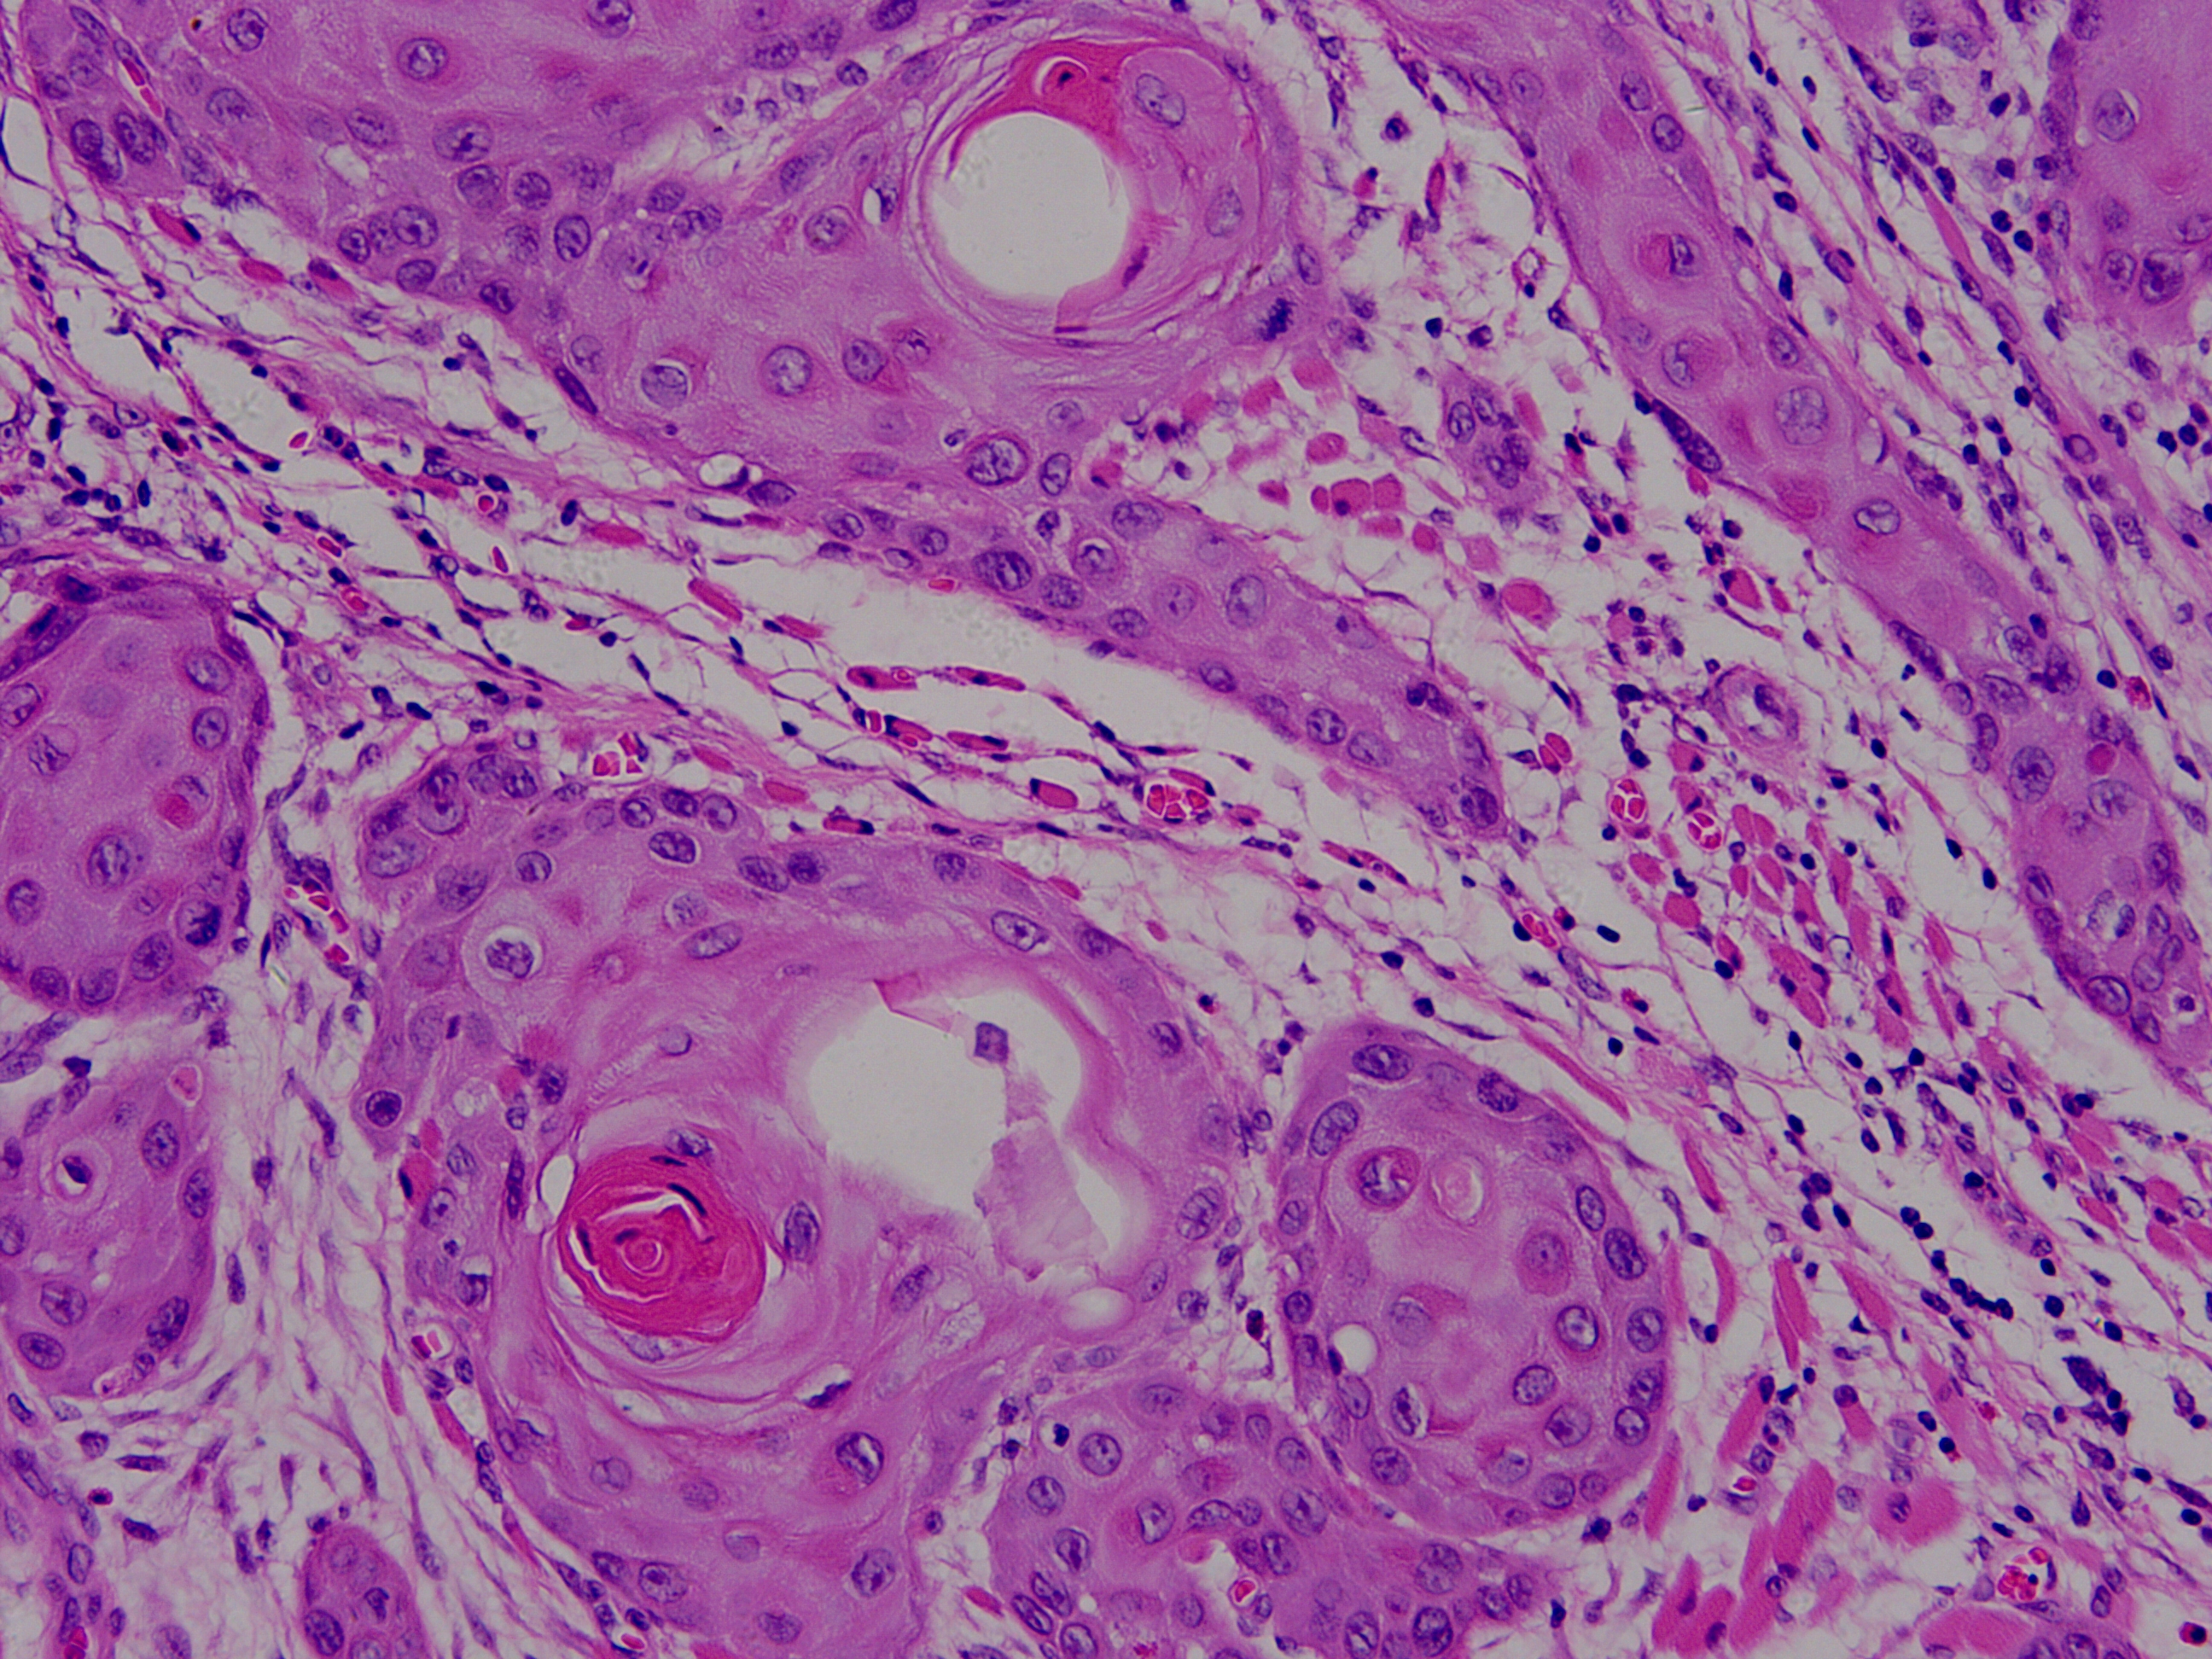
(H&E, 20x objective)
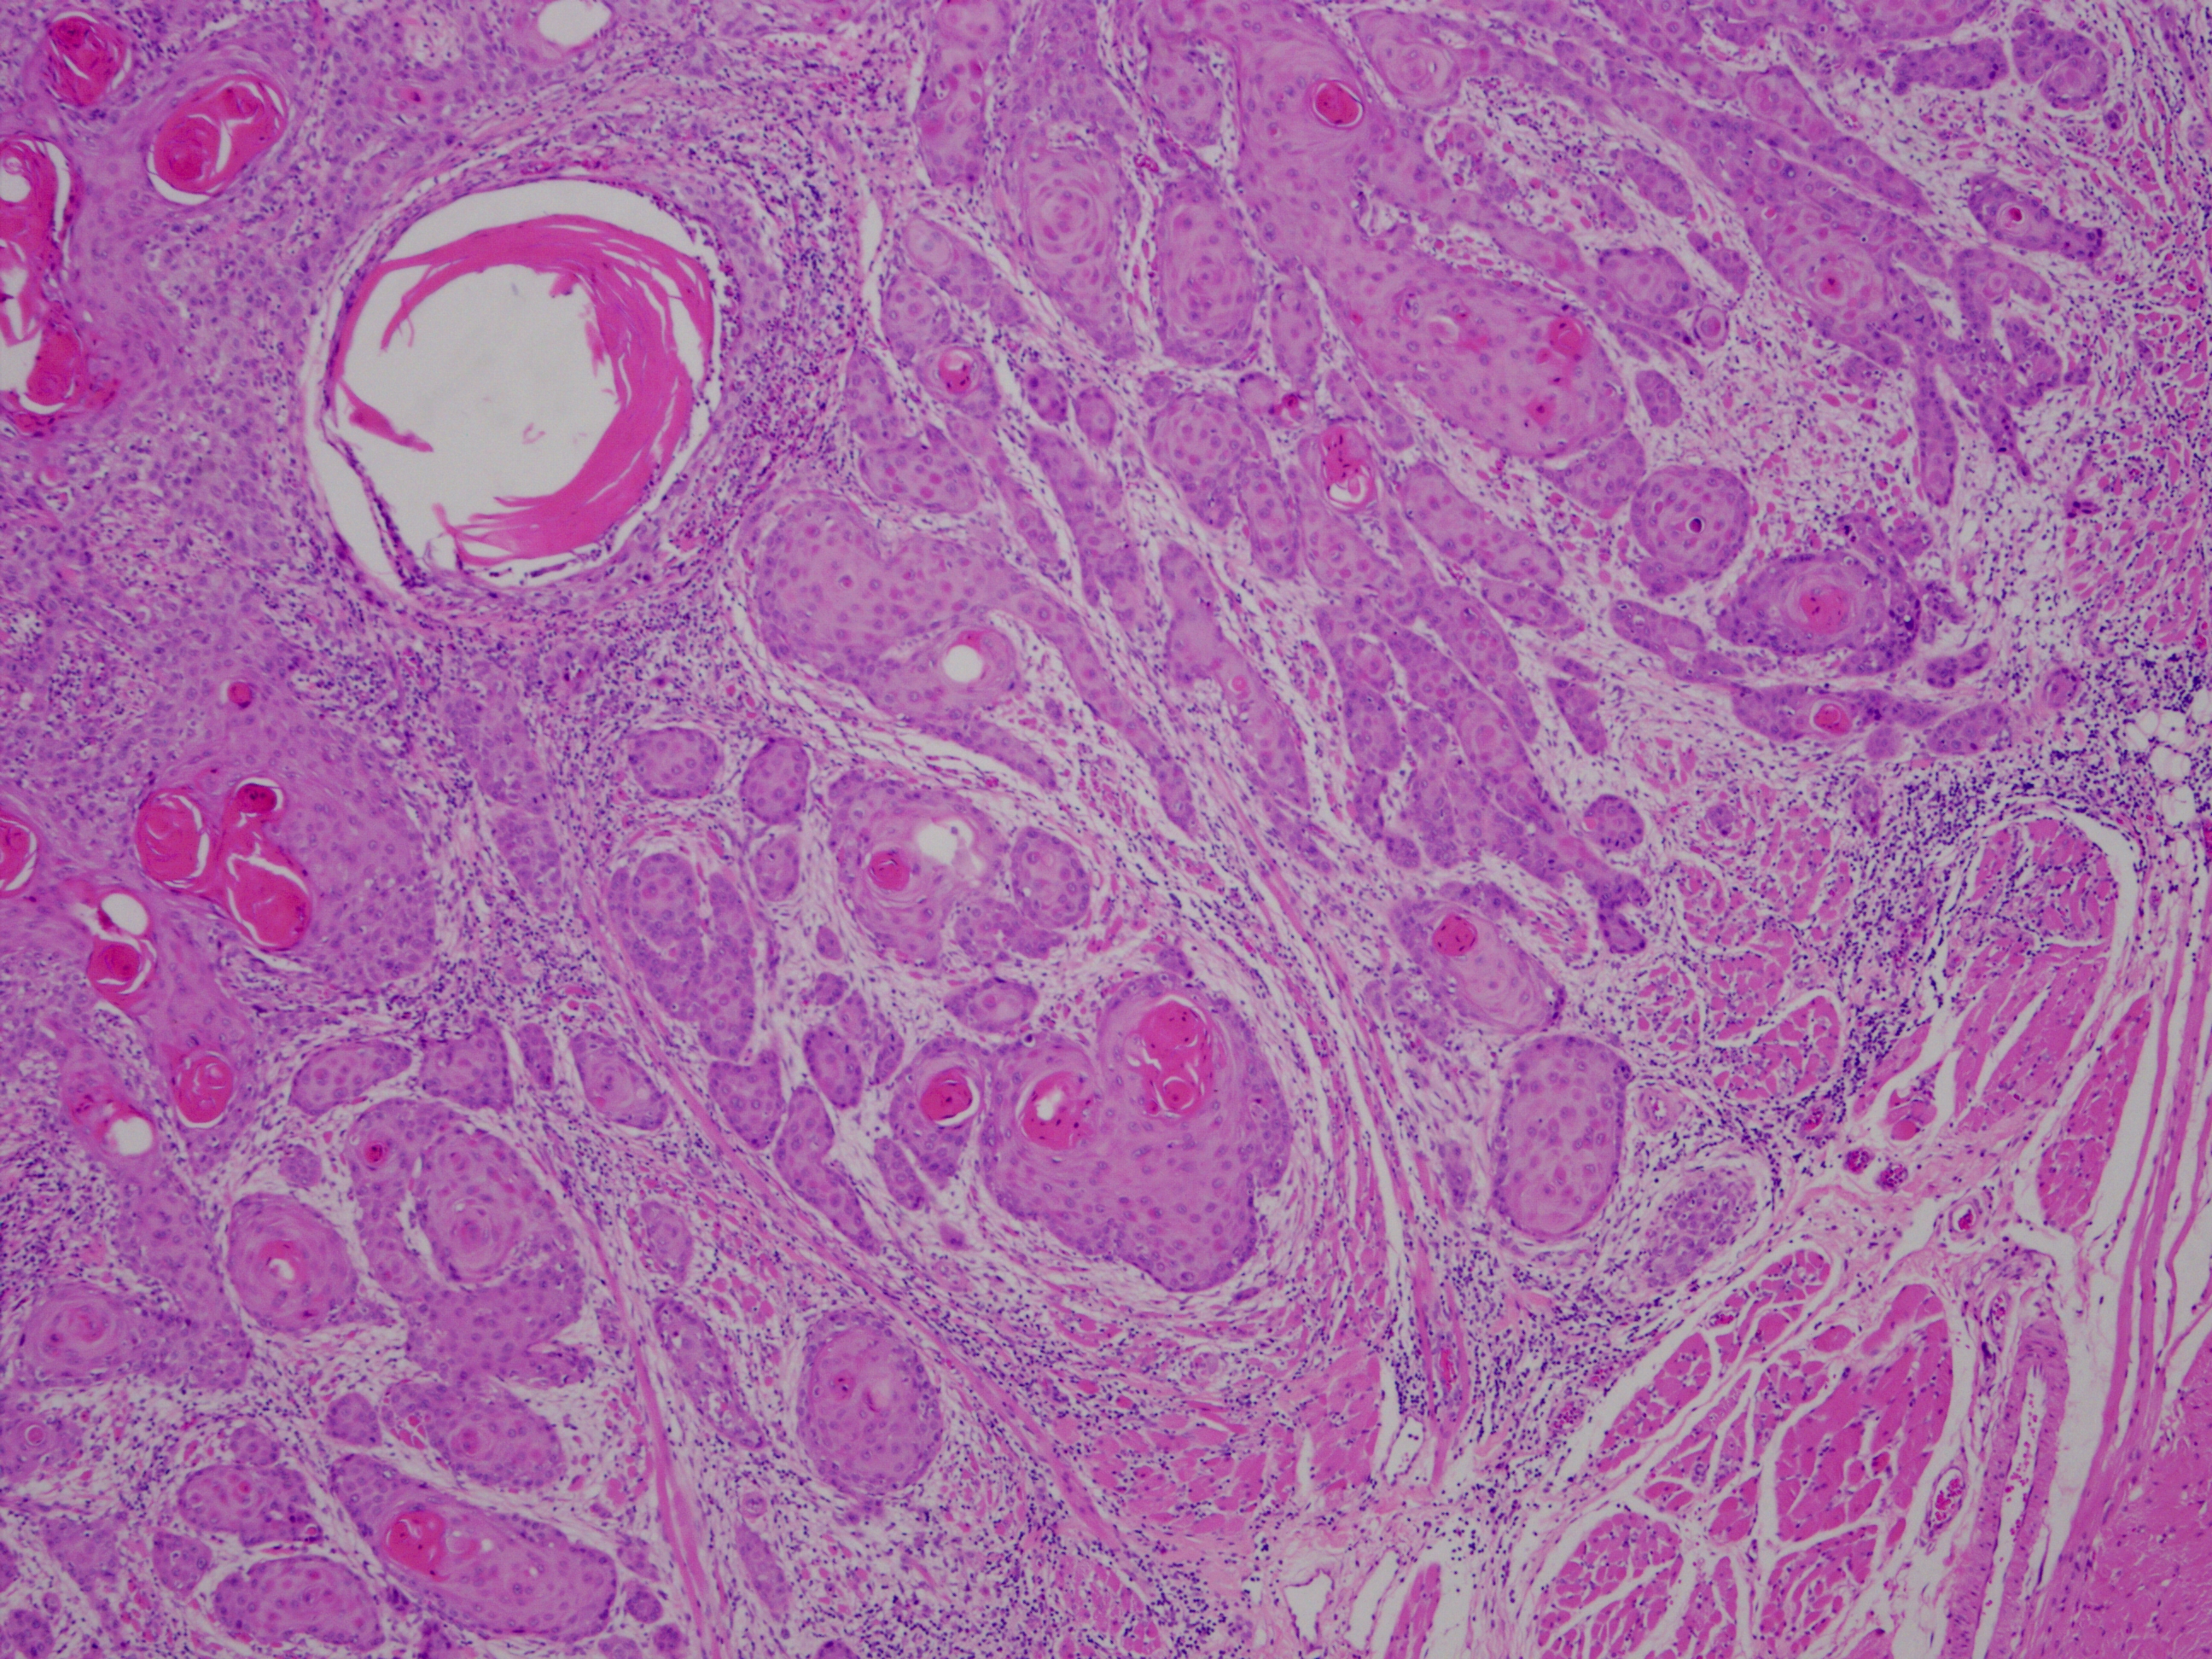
(H&E, 4x objective)
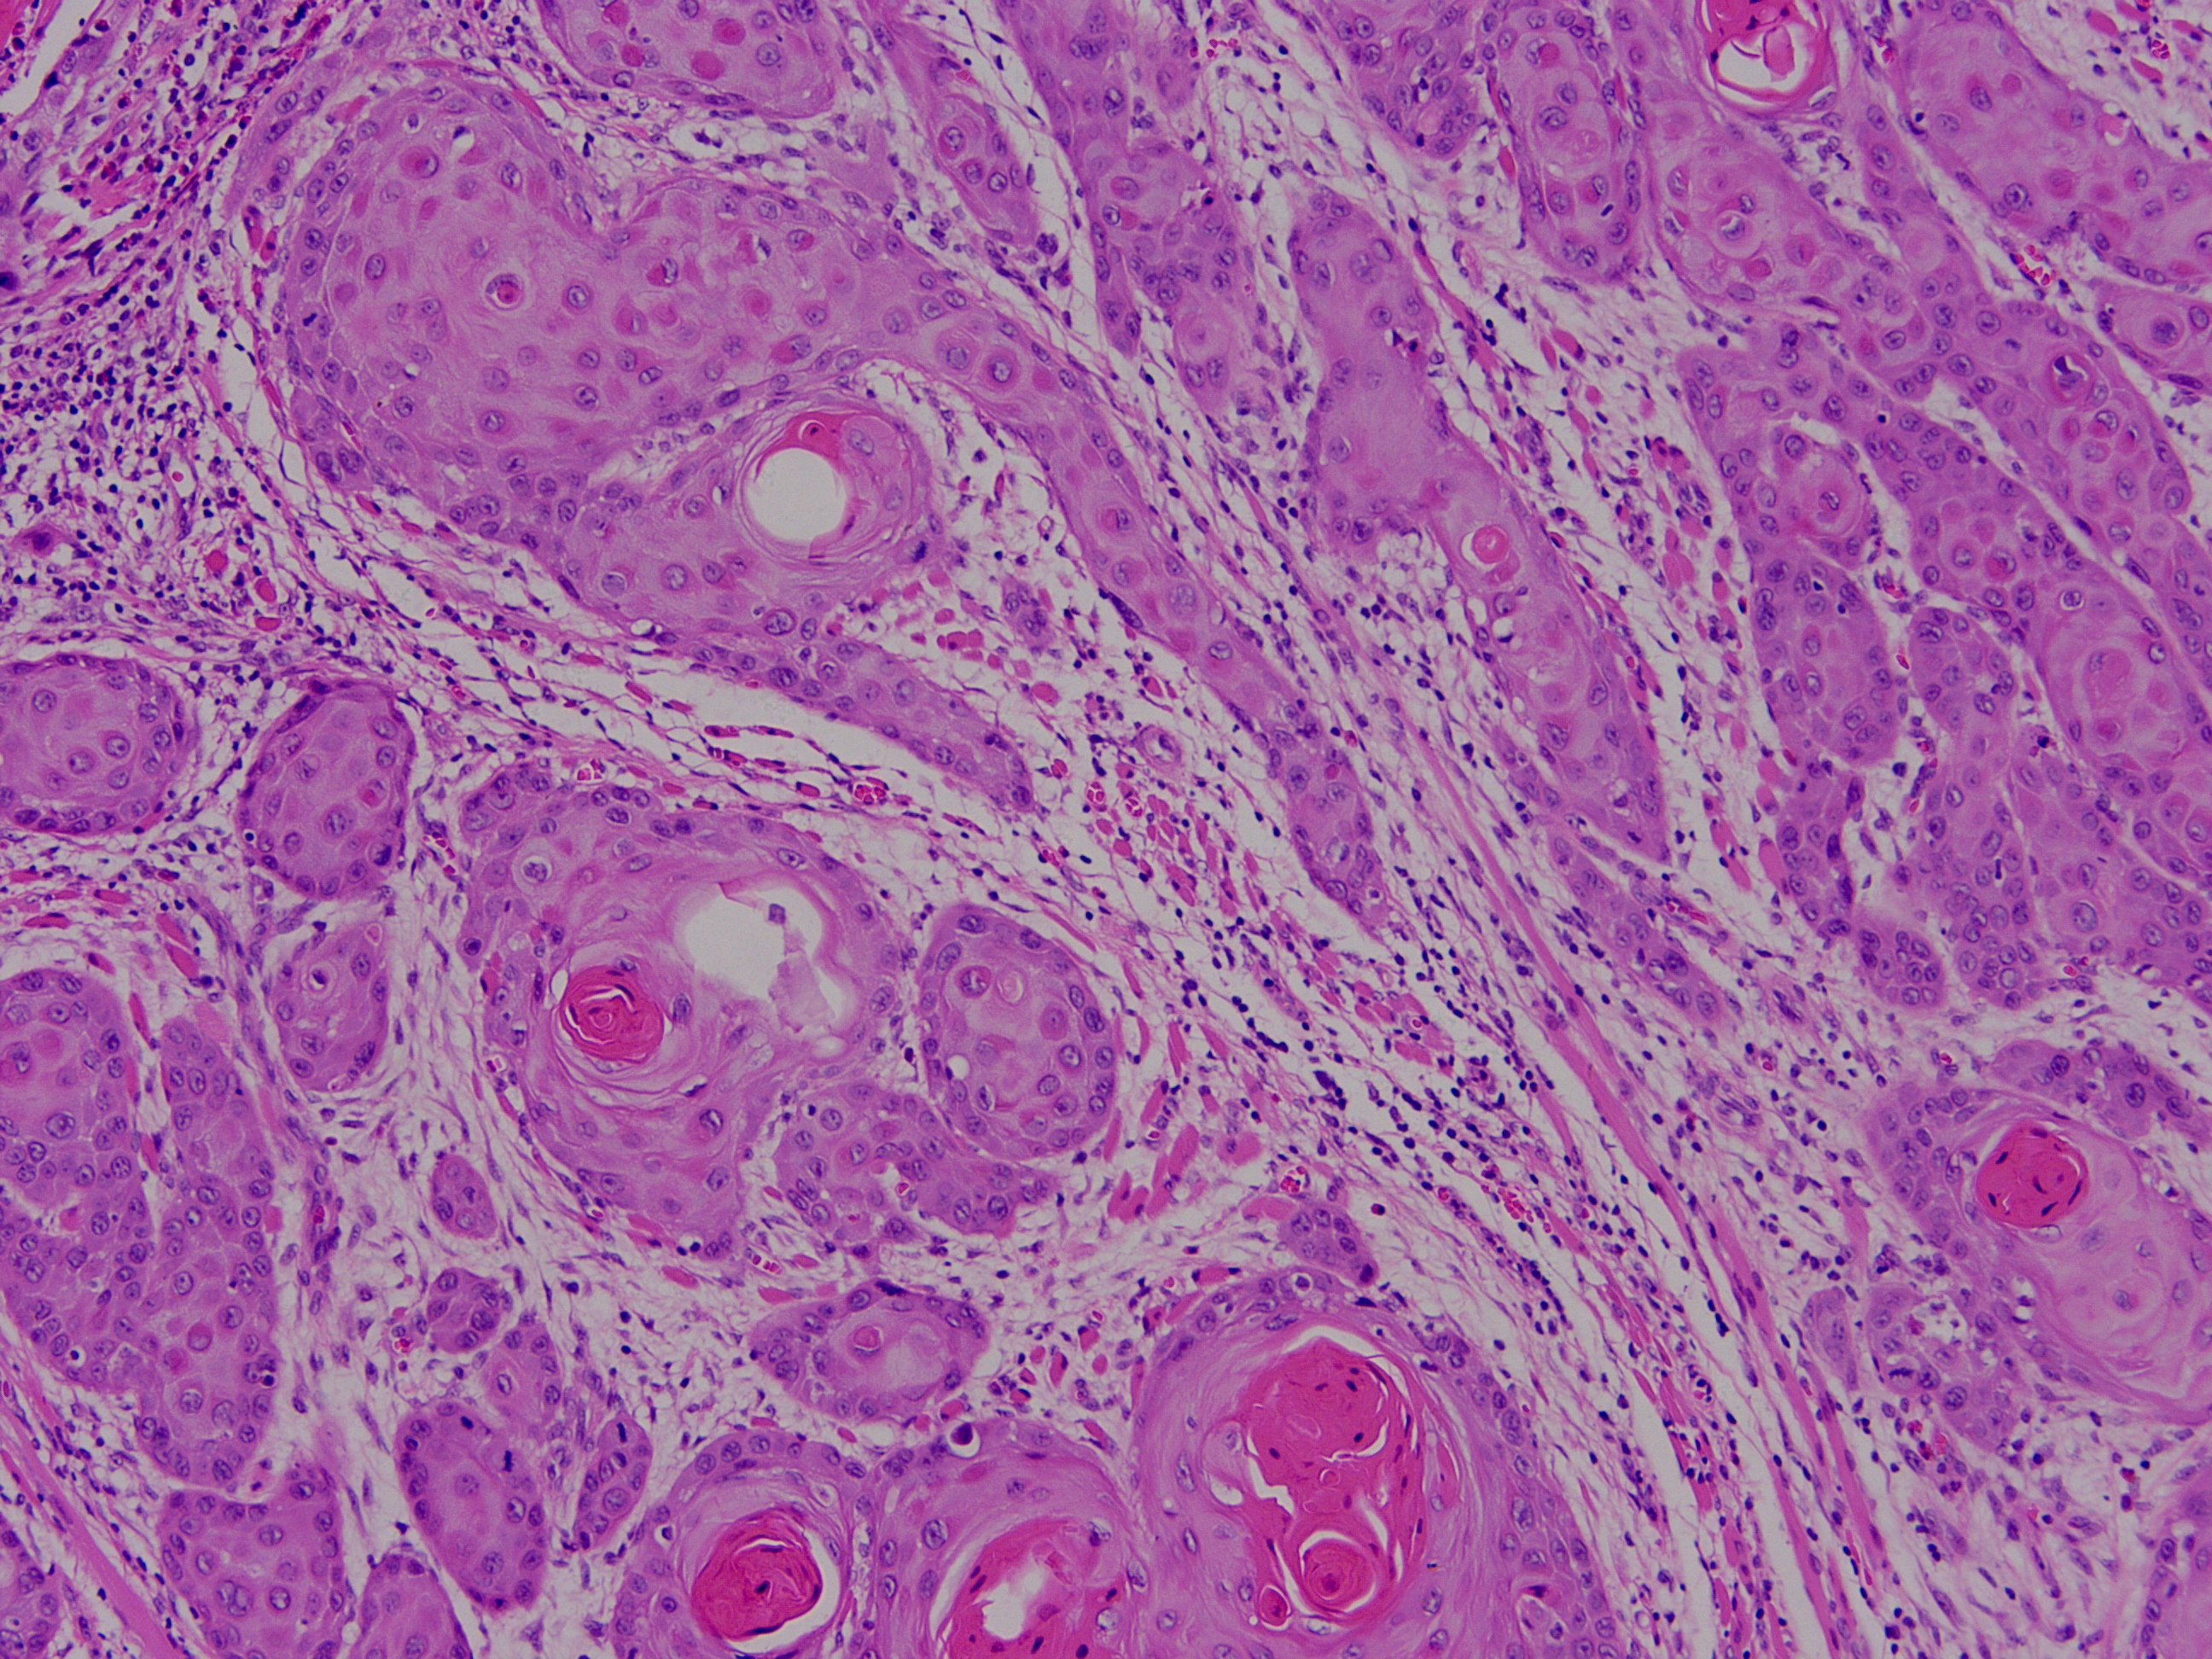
(H&E, 10x objective)
Three views of one area: a lesion removed from the tongue, stained with H&E, showing the core of the tumor.
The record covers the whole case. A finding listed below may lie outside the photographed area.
{
  "diagnosis": "oral squamous cell carcinoma",
  "differentiation": "moderately differentiated",
  "recorded_in_chart": {
    "perineural_invasion": false,
    "vascular_invasion": false,
    "lymph_node_metastasis": true,
    "resection_margin": "negative"
  }
}